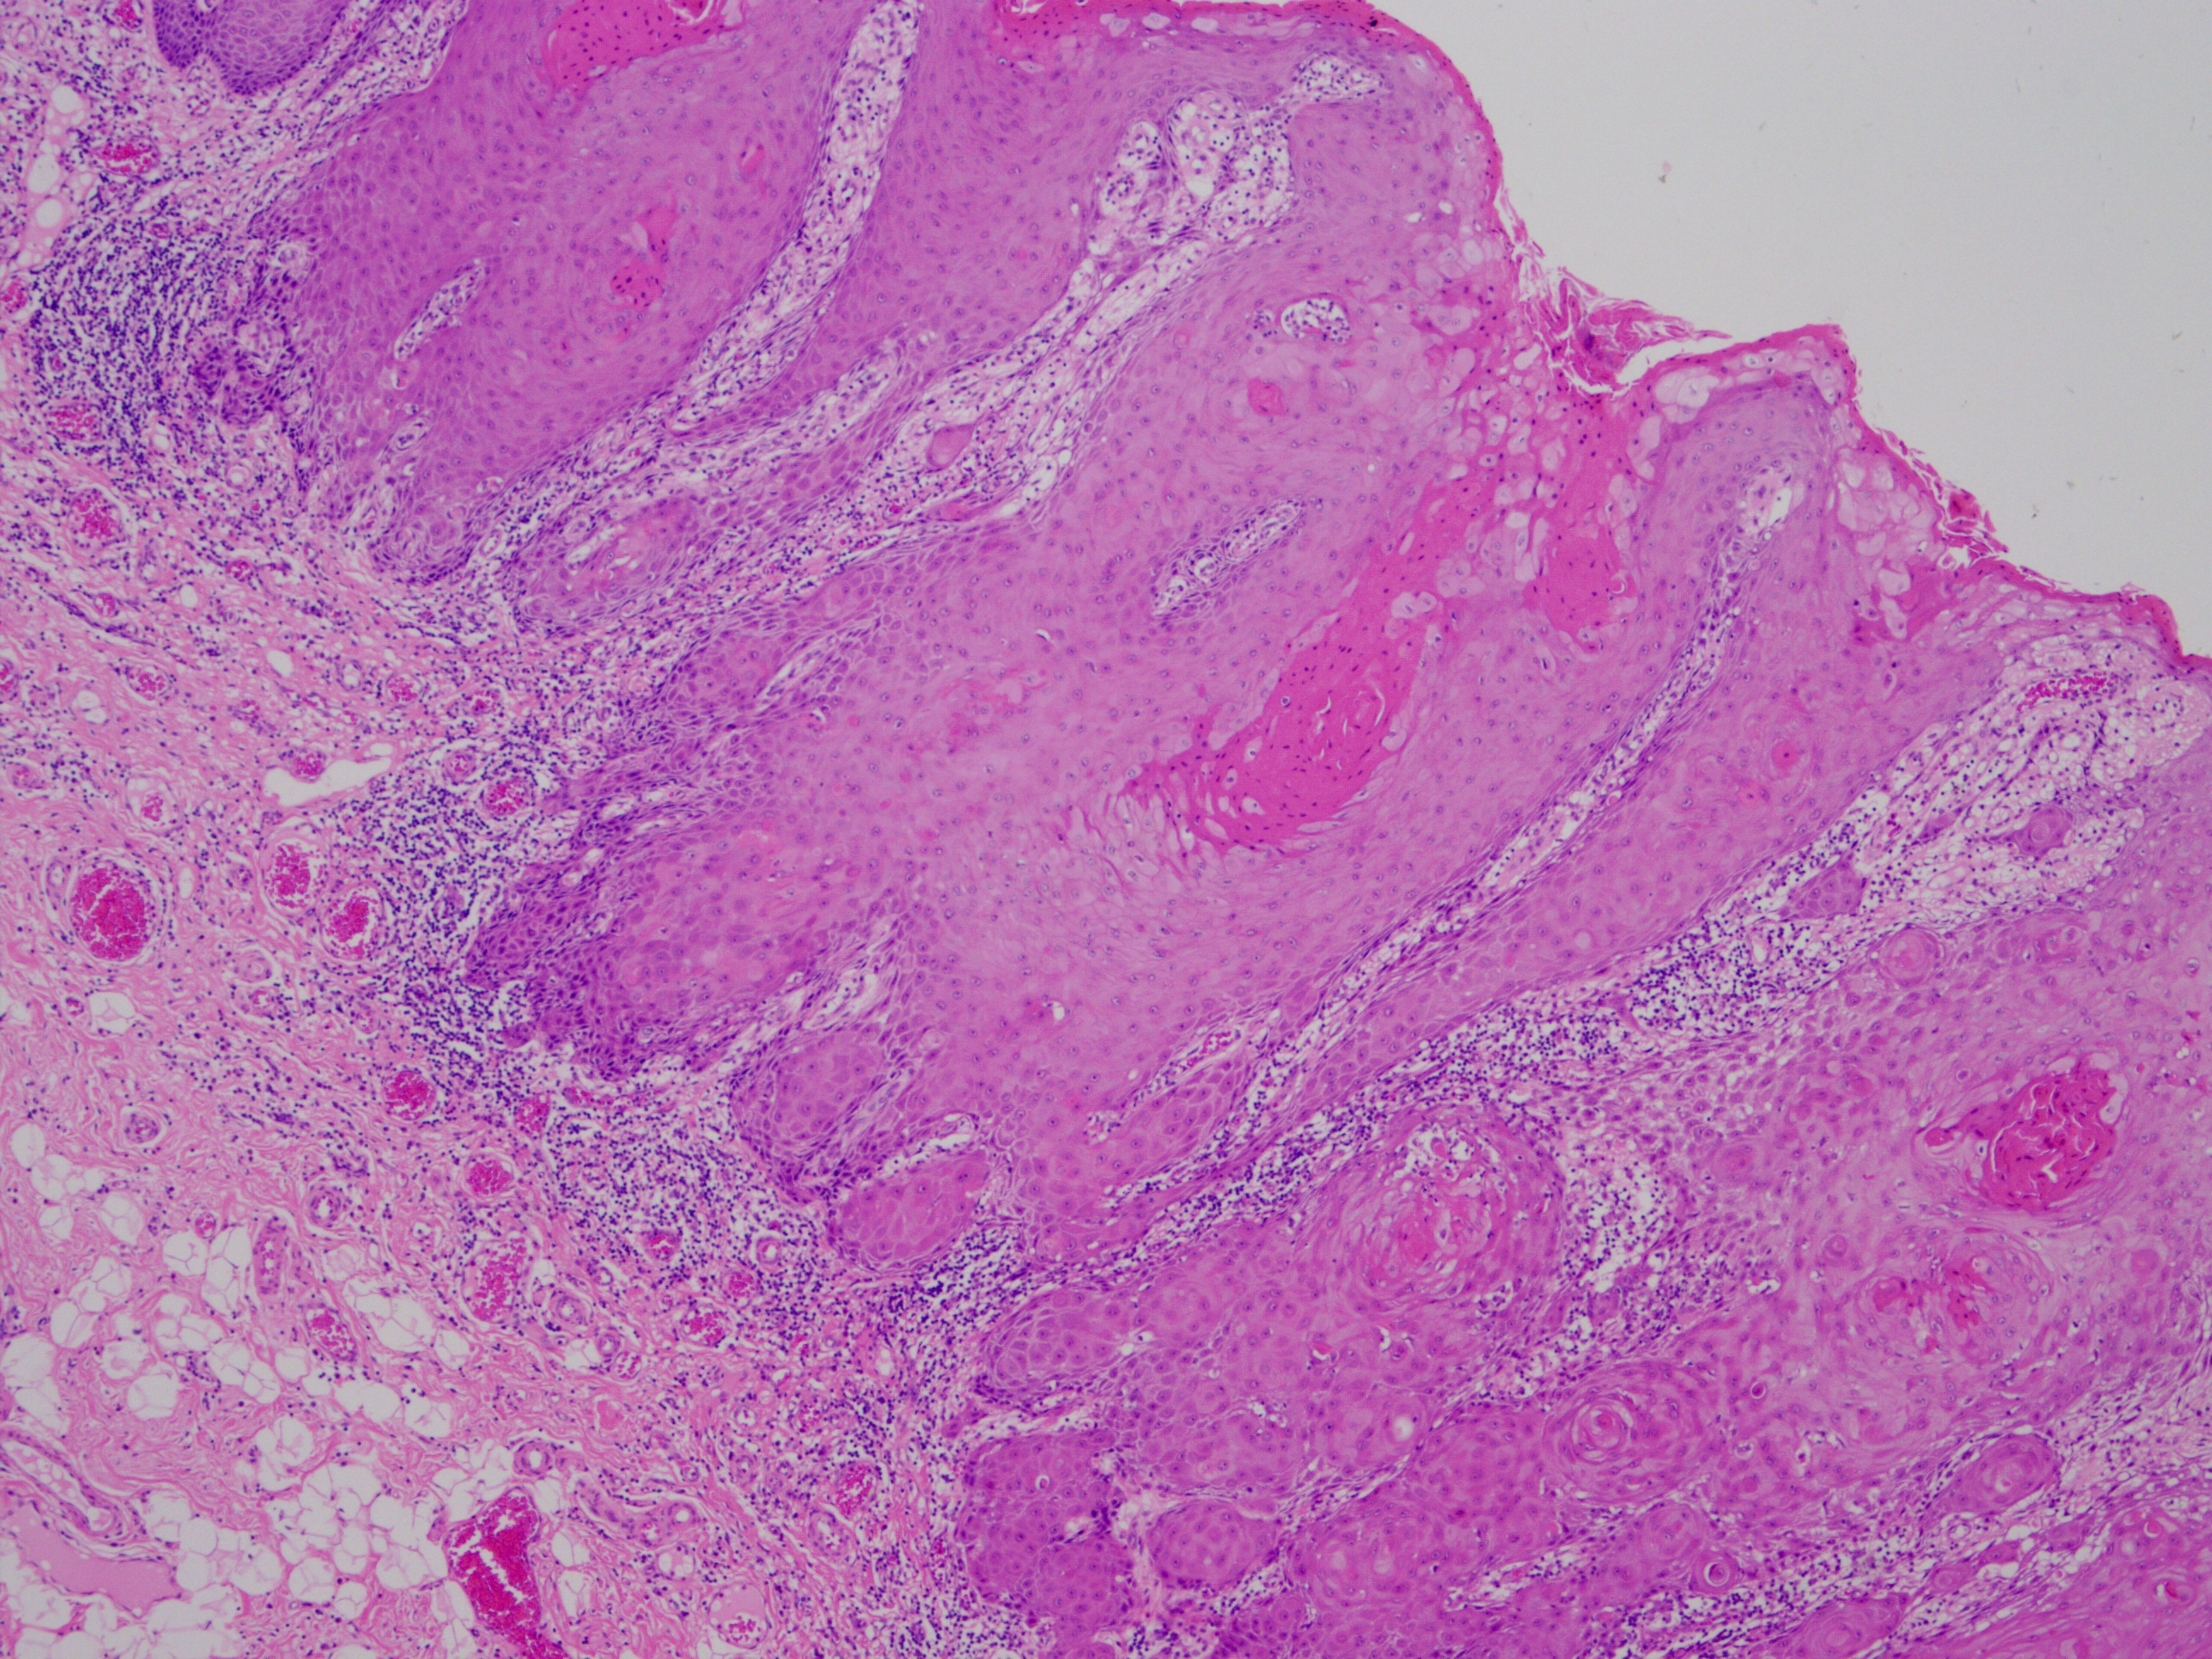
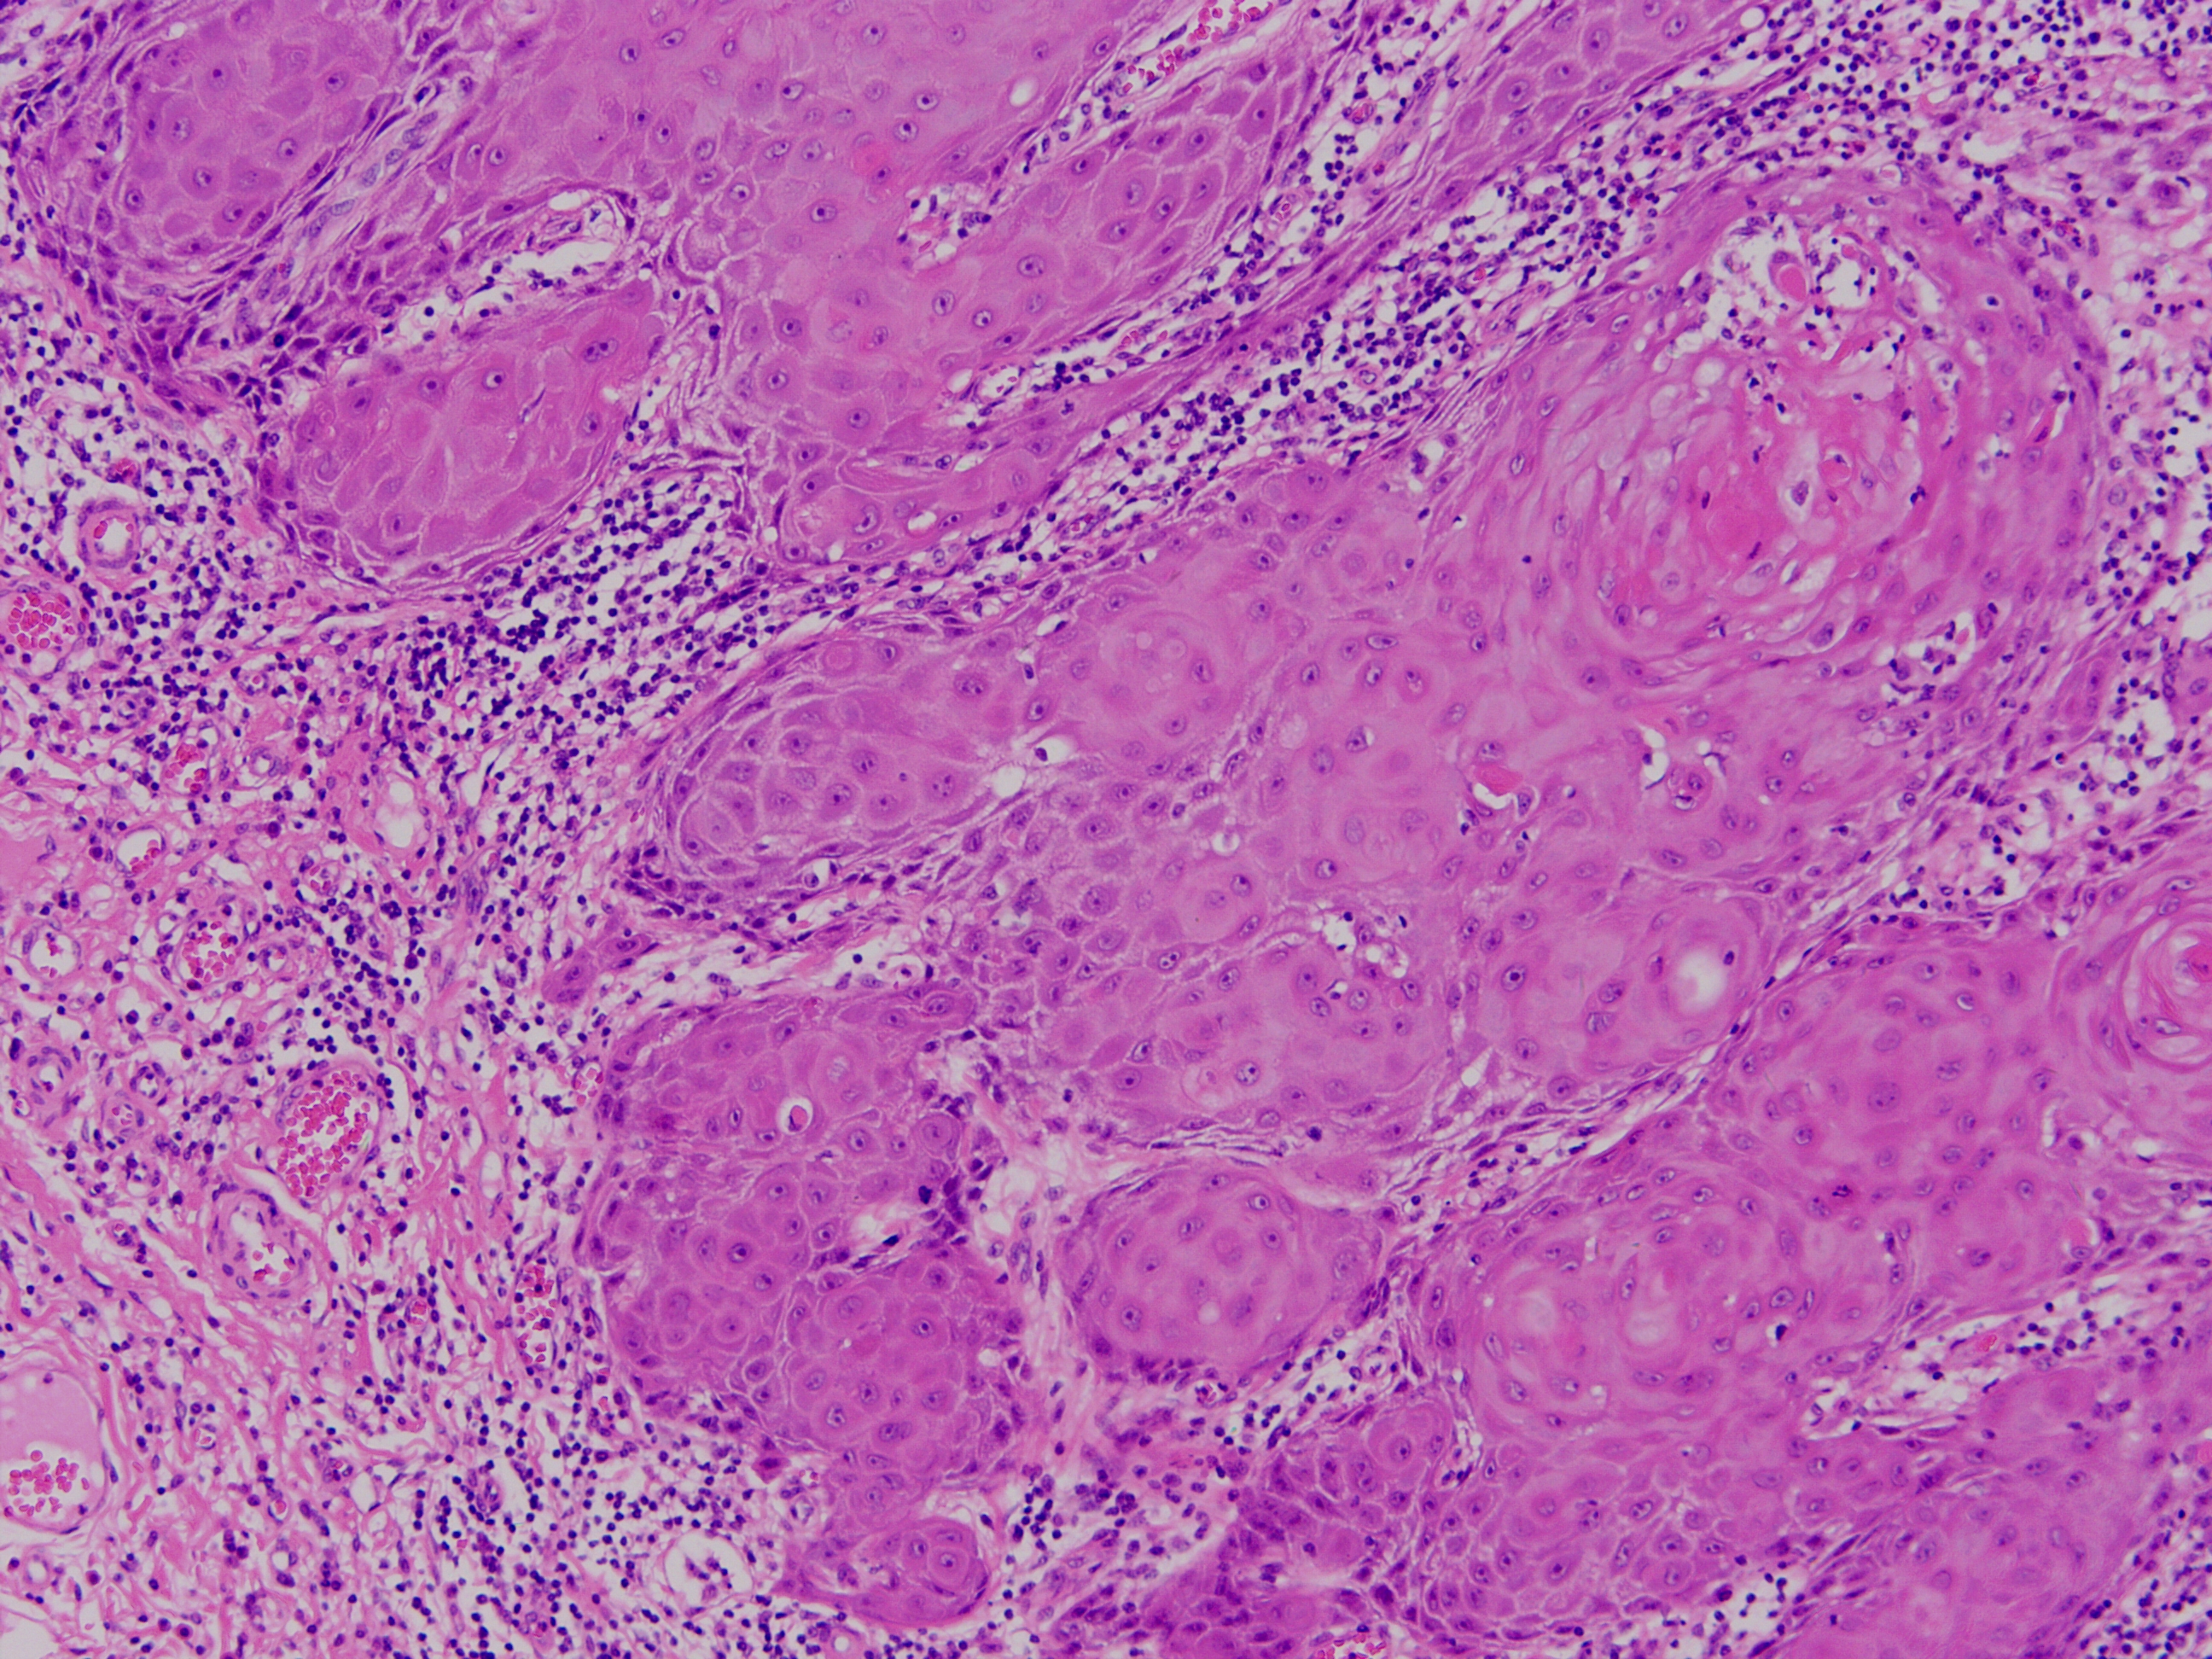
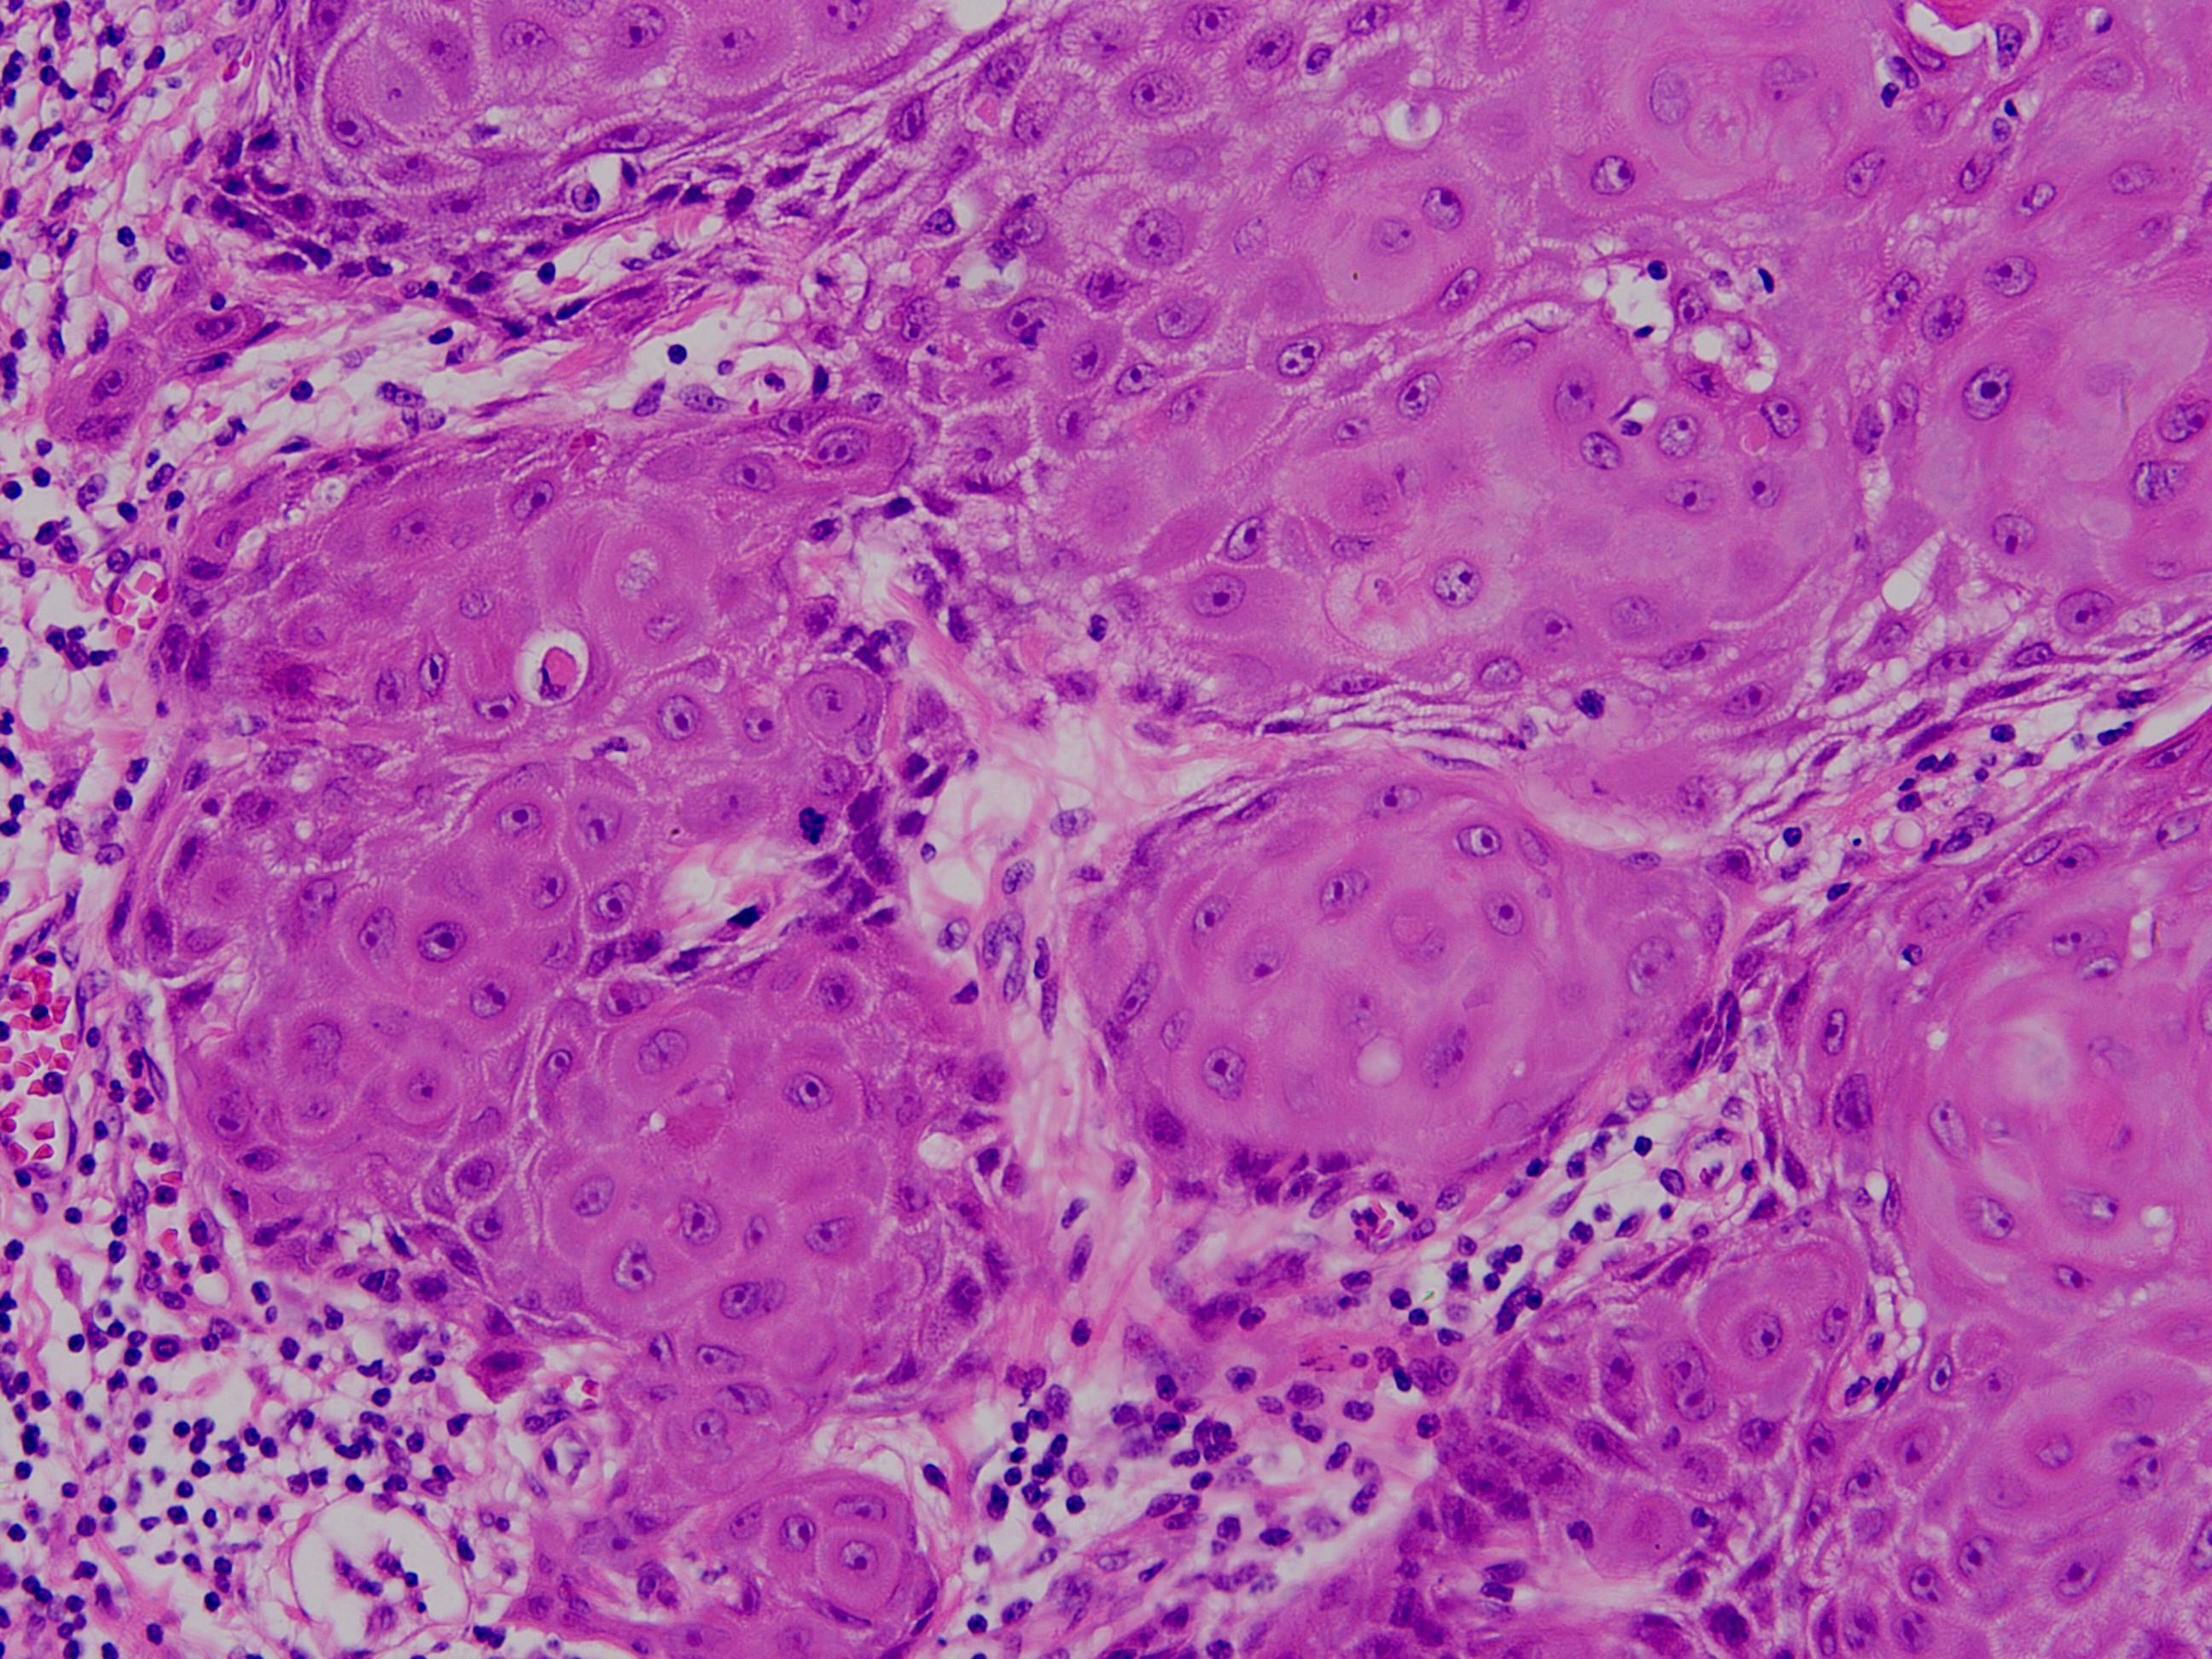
Three views of one area using 4x, 10x and 20x objectives, in that order: a lesion removed from the tongue, stained with H&E, showing the core of the tumor.
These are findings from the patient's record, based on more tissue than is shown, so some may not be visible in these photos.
Diagnosis: squamous cell carcinoma
Histologic grade: moderately differentiated
Vascular invasion: not recorded
Perineural invasion: recorded
Regional lymph node metastasis: recorded
Resection margin: clear of tumor